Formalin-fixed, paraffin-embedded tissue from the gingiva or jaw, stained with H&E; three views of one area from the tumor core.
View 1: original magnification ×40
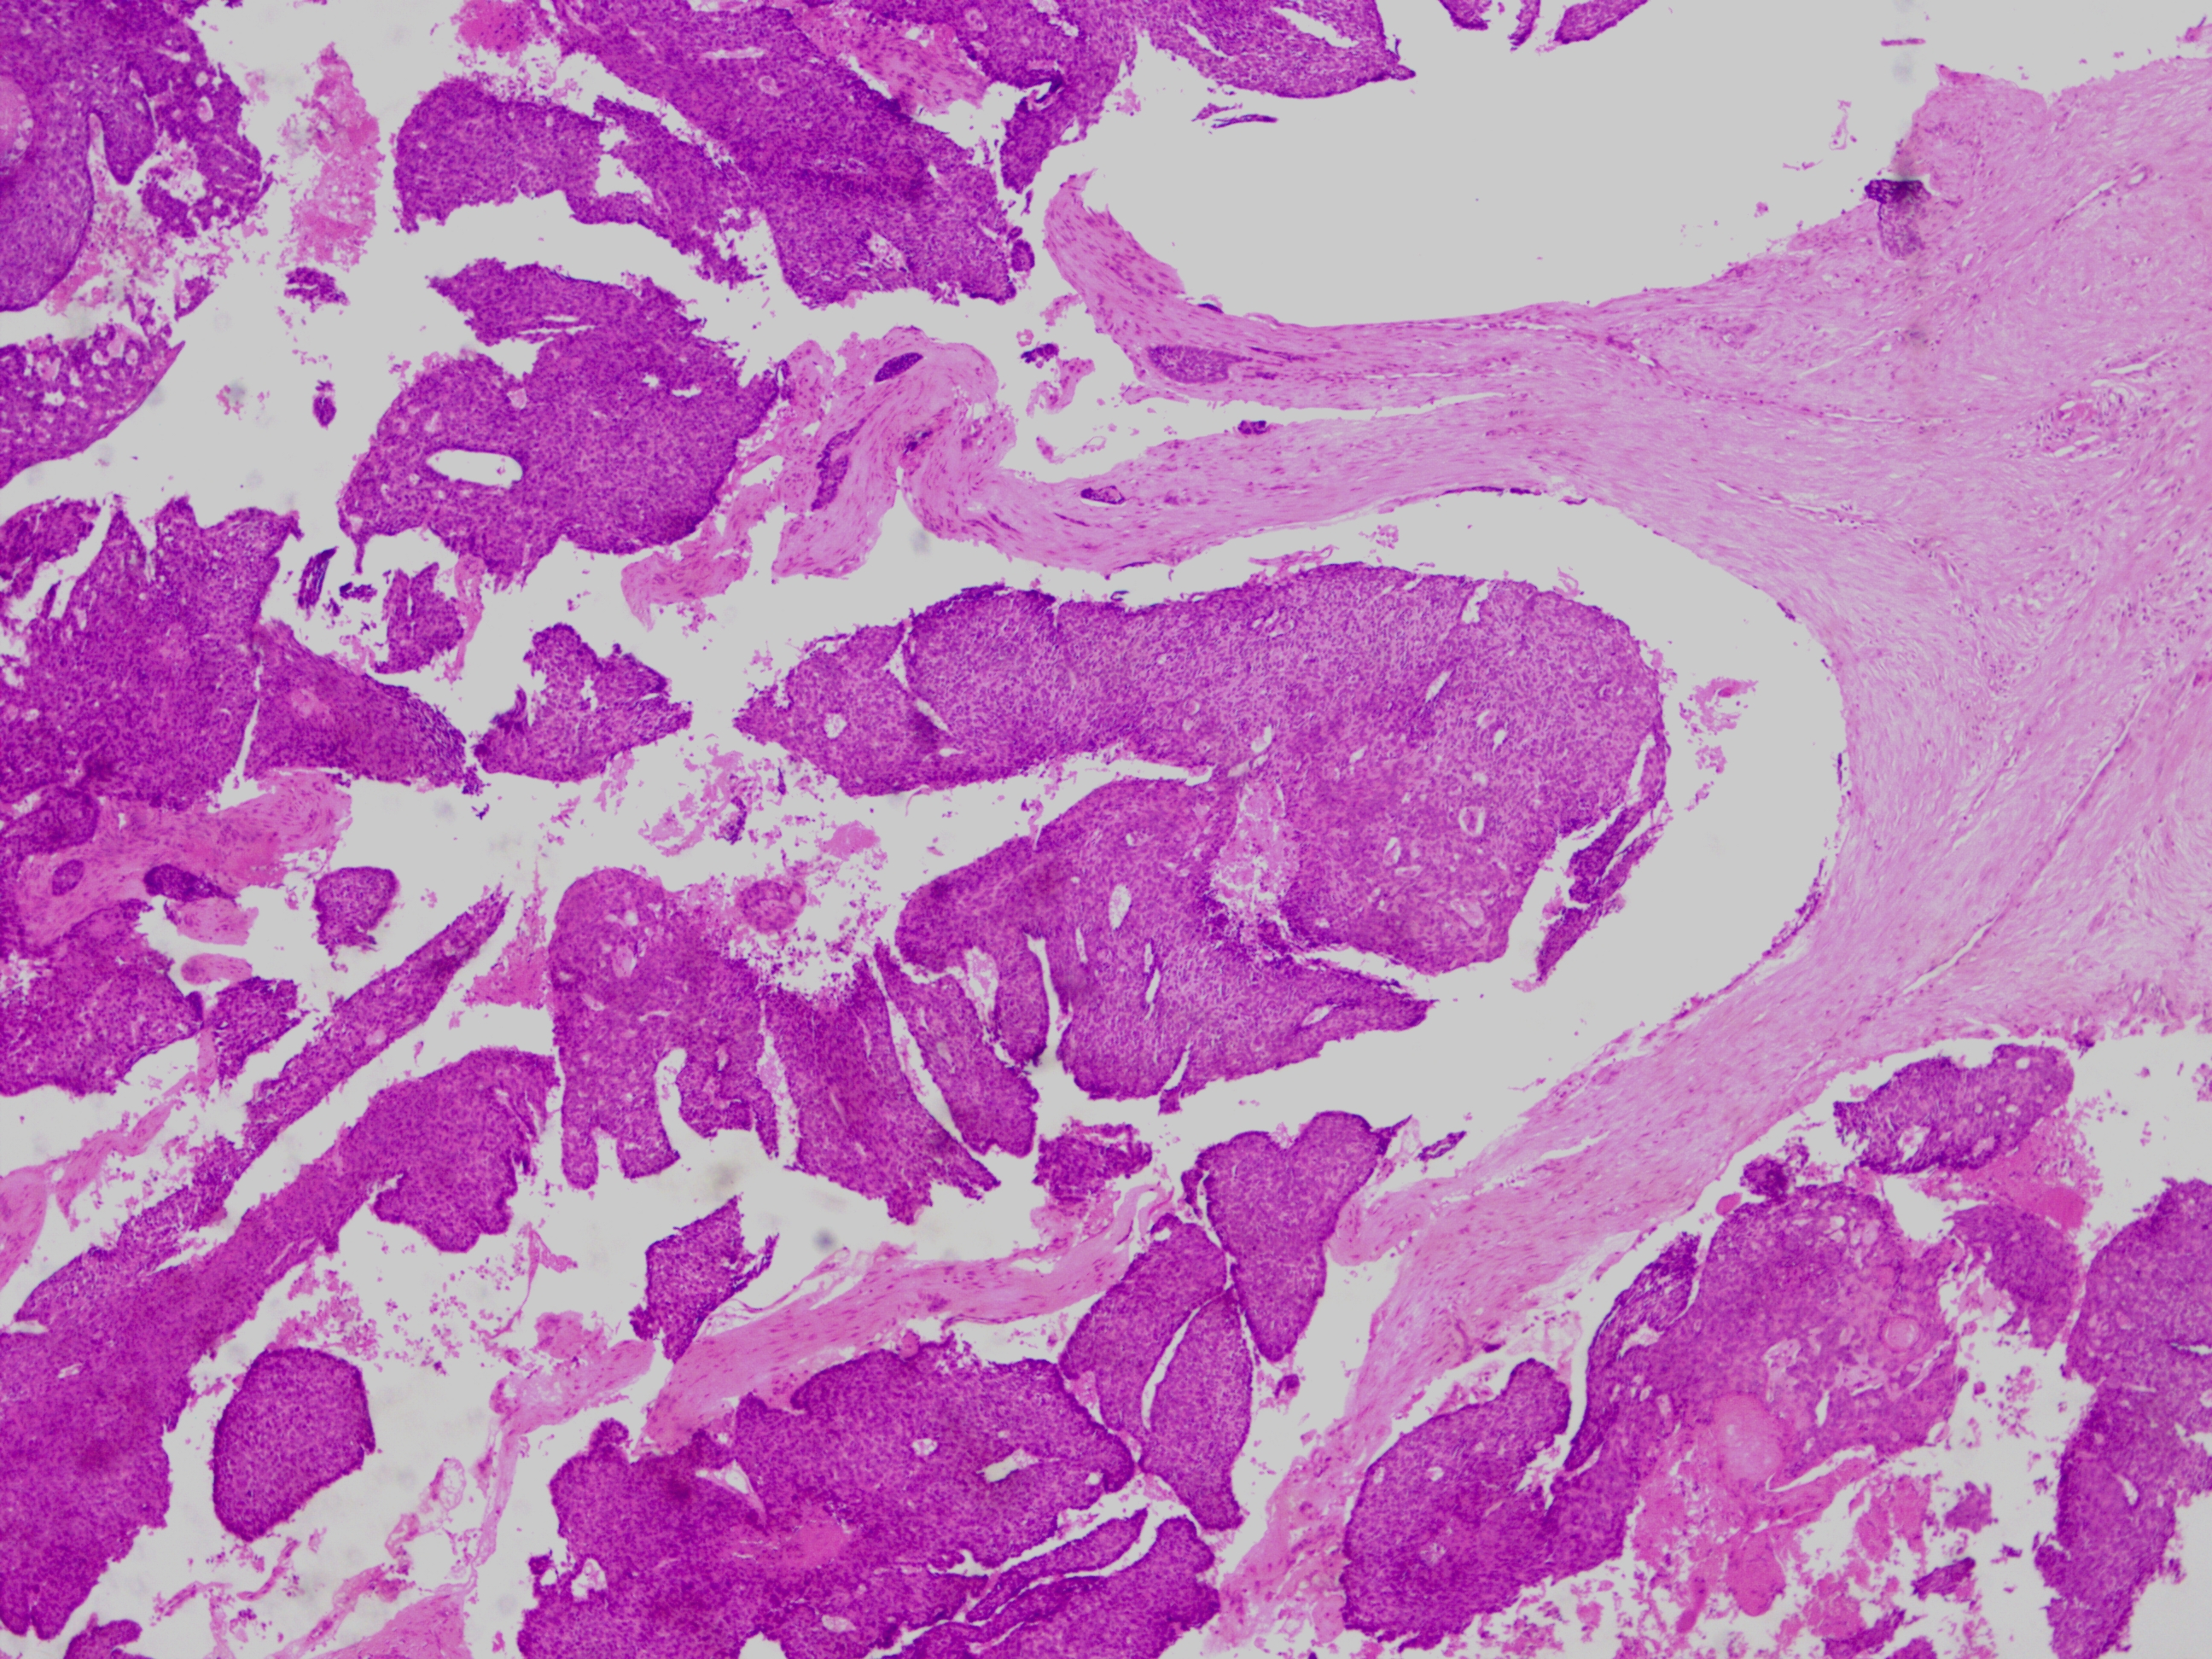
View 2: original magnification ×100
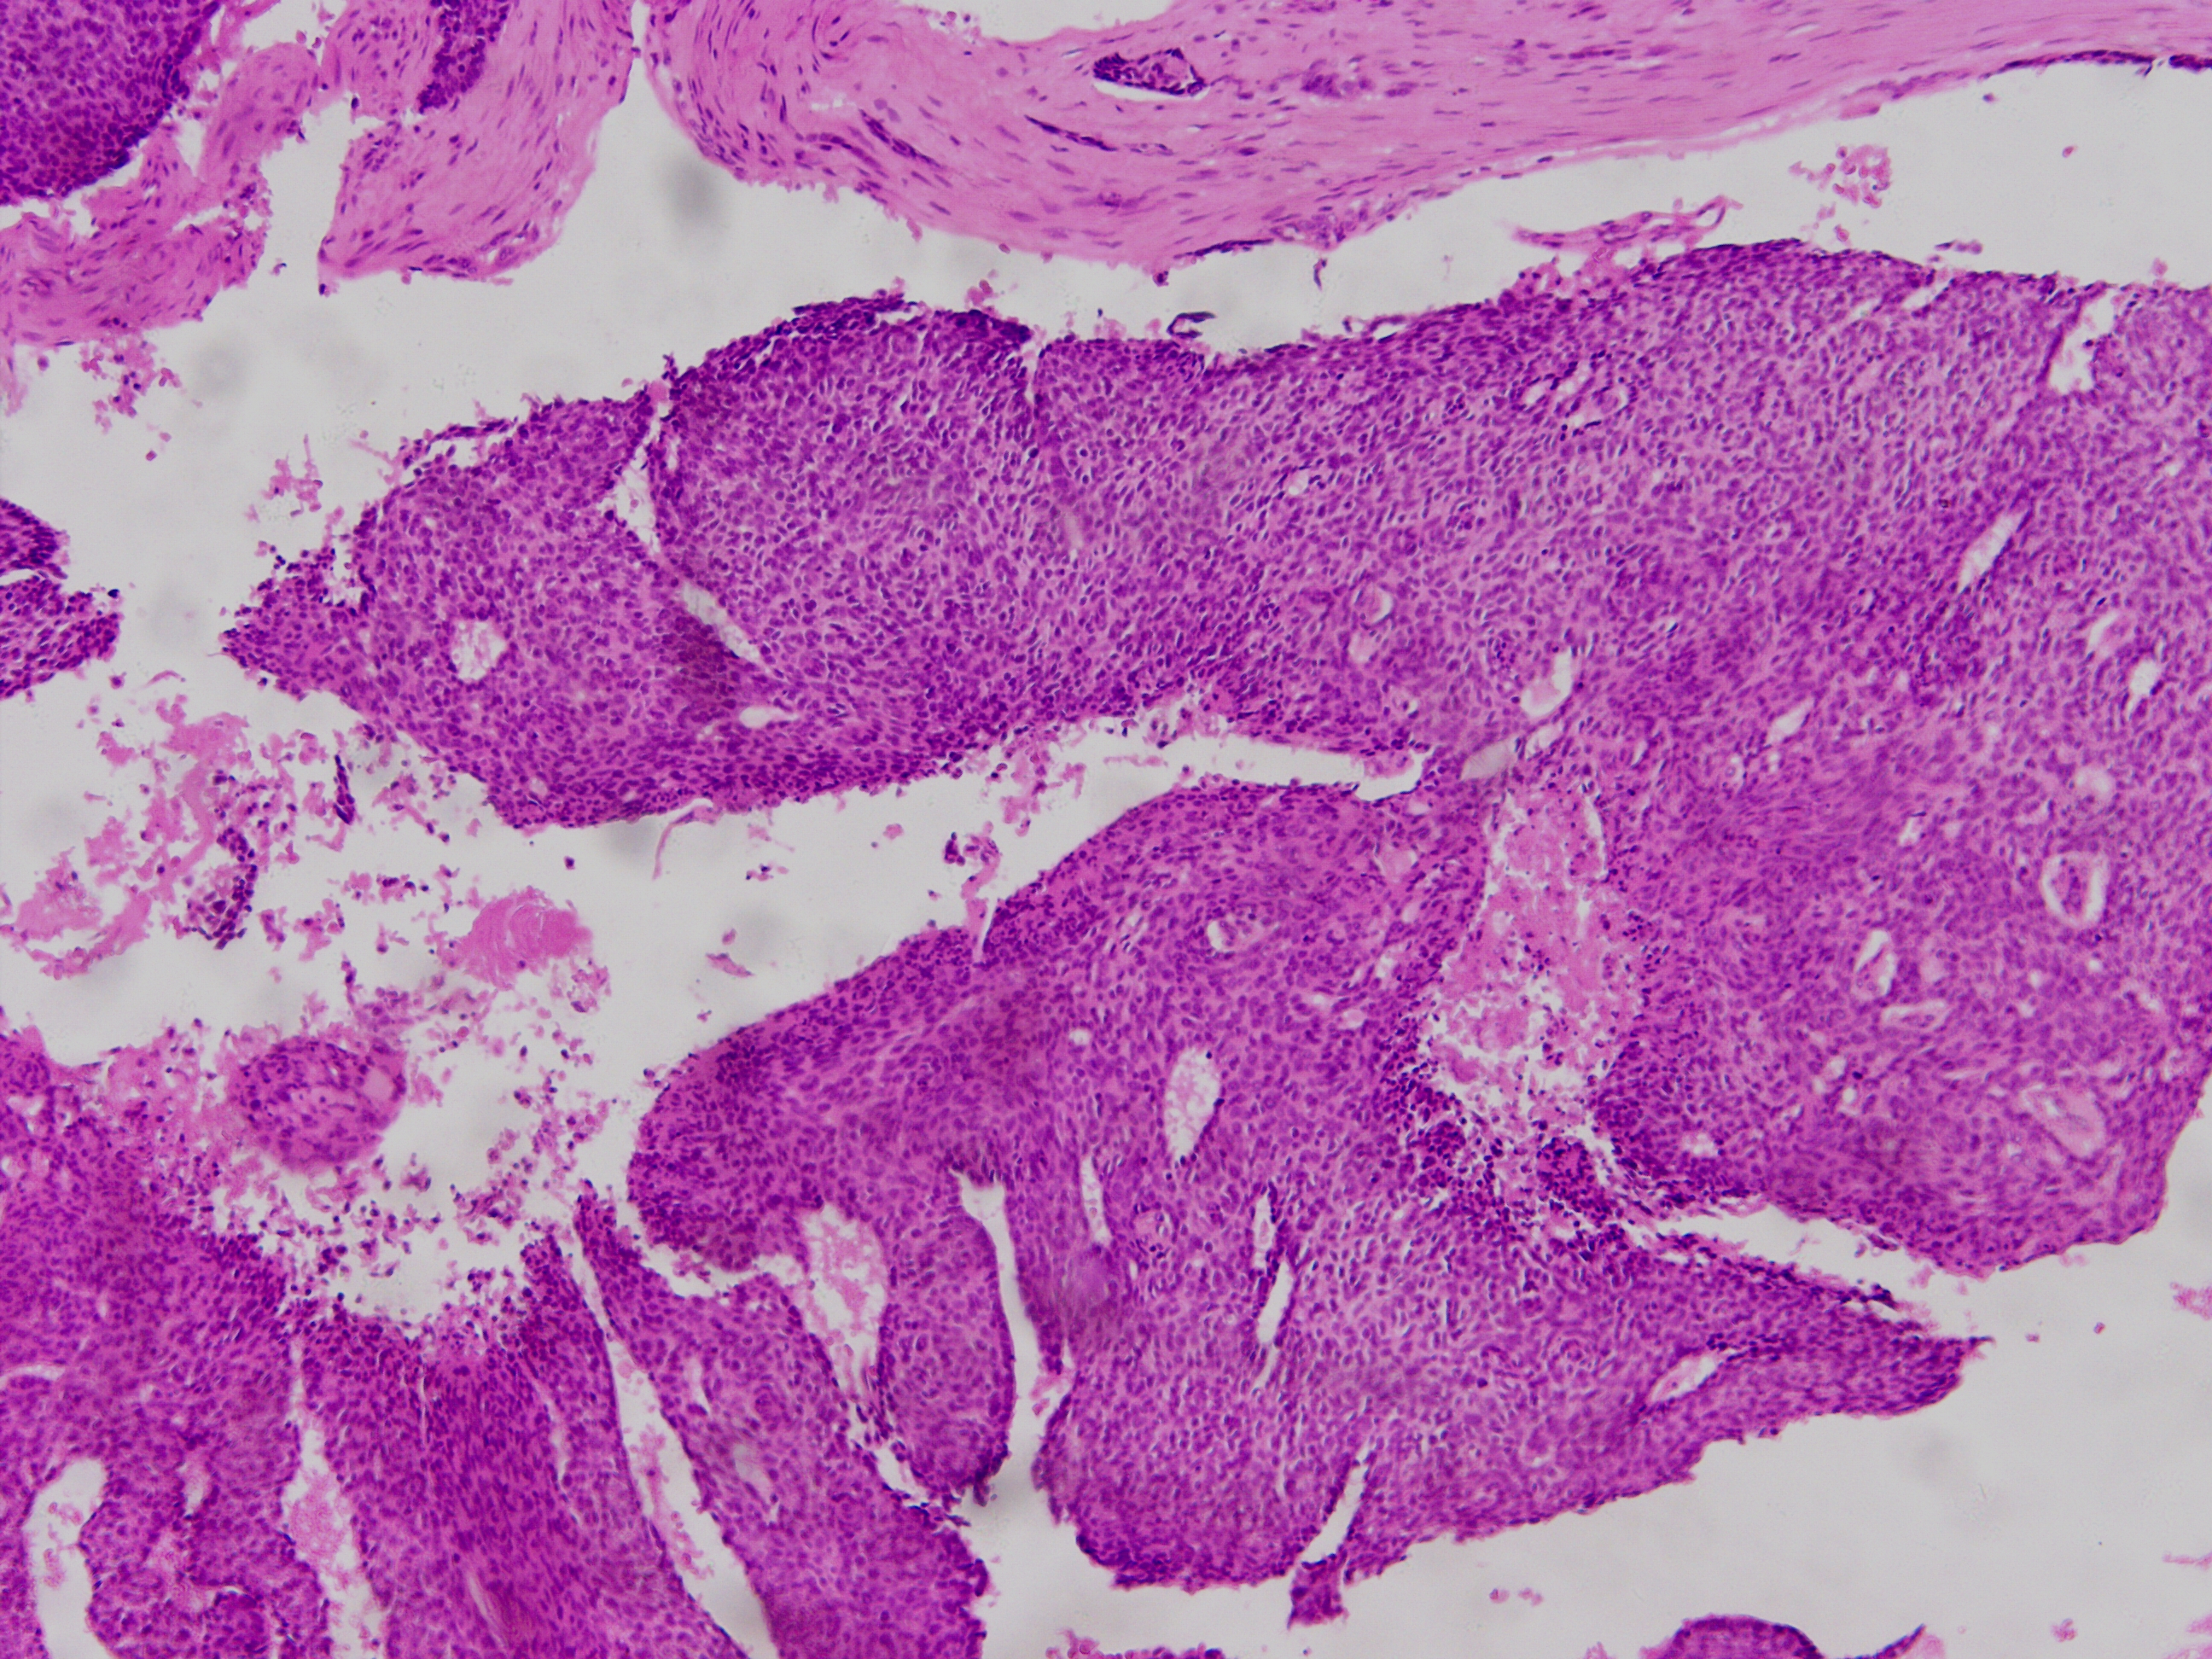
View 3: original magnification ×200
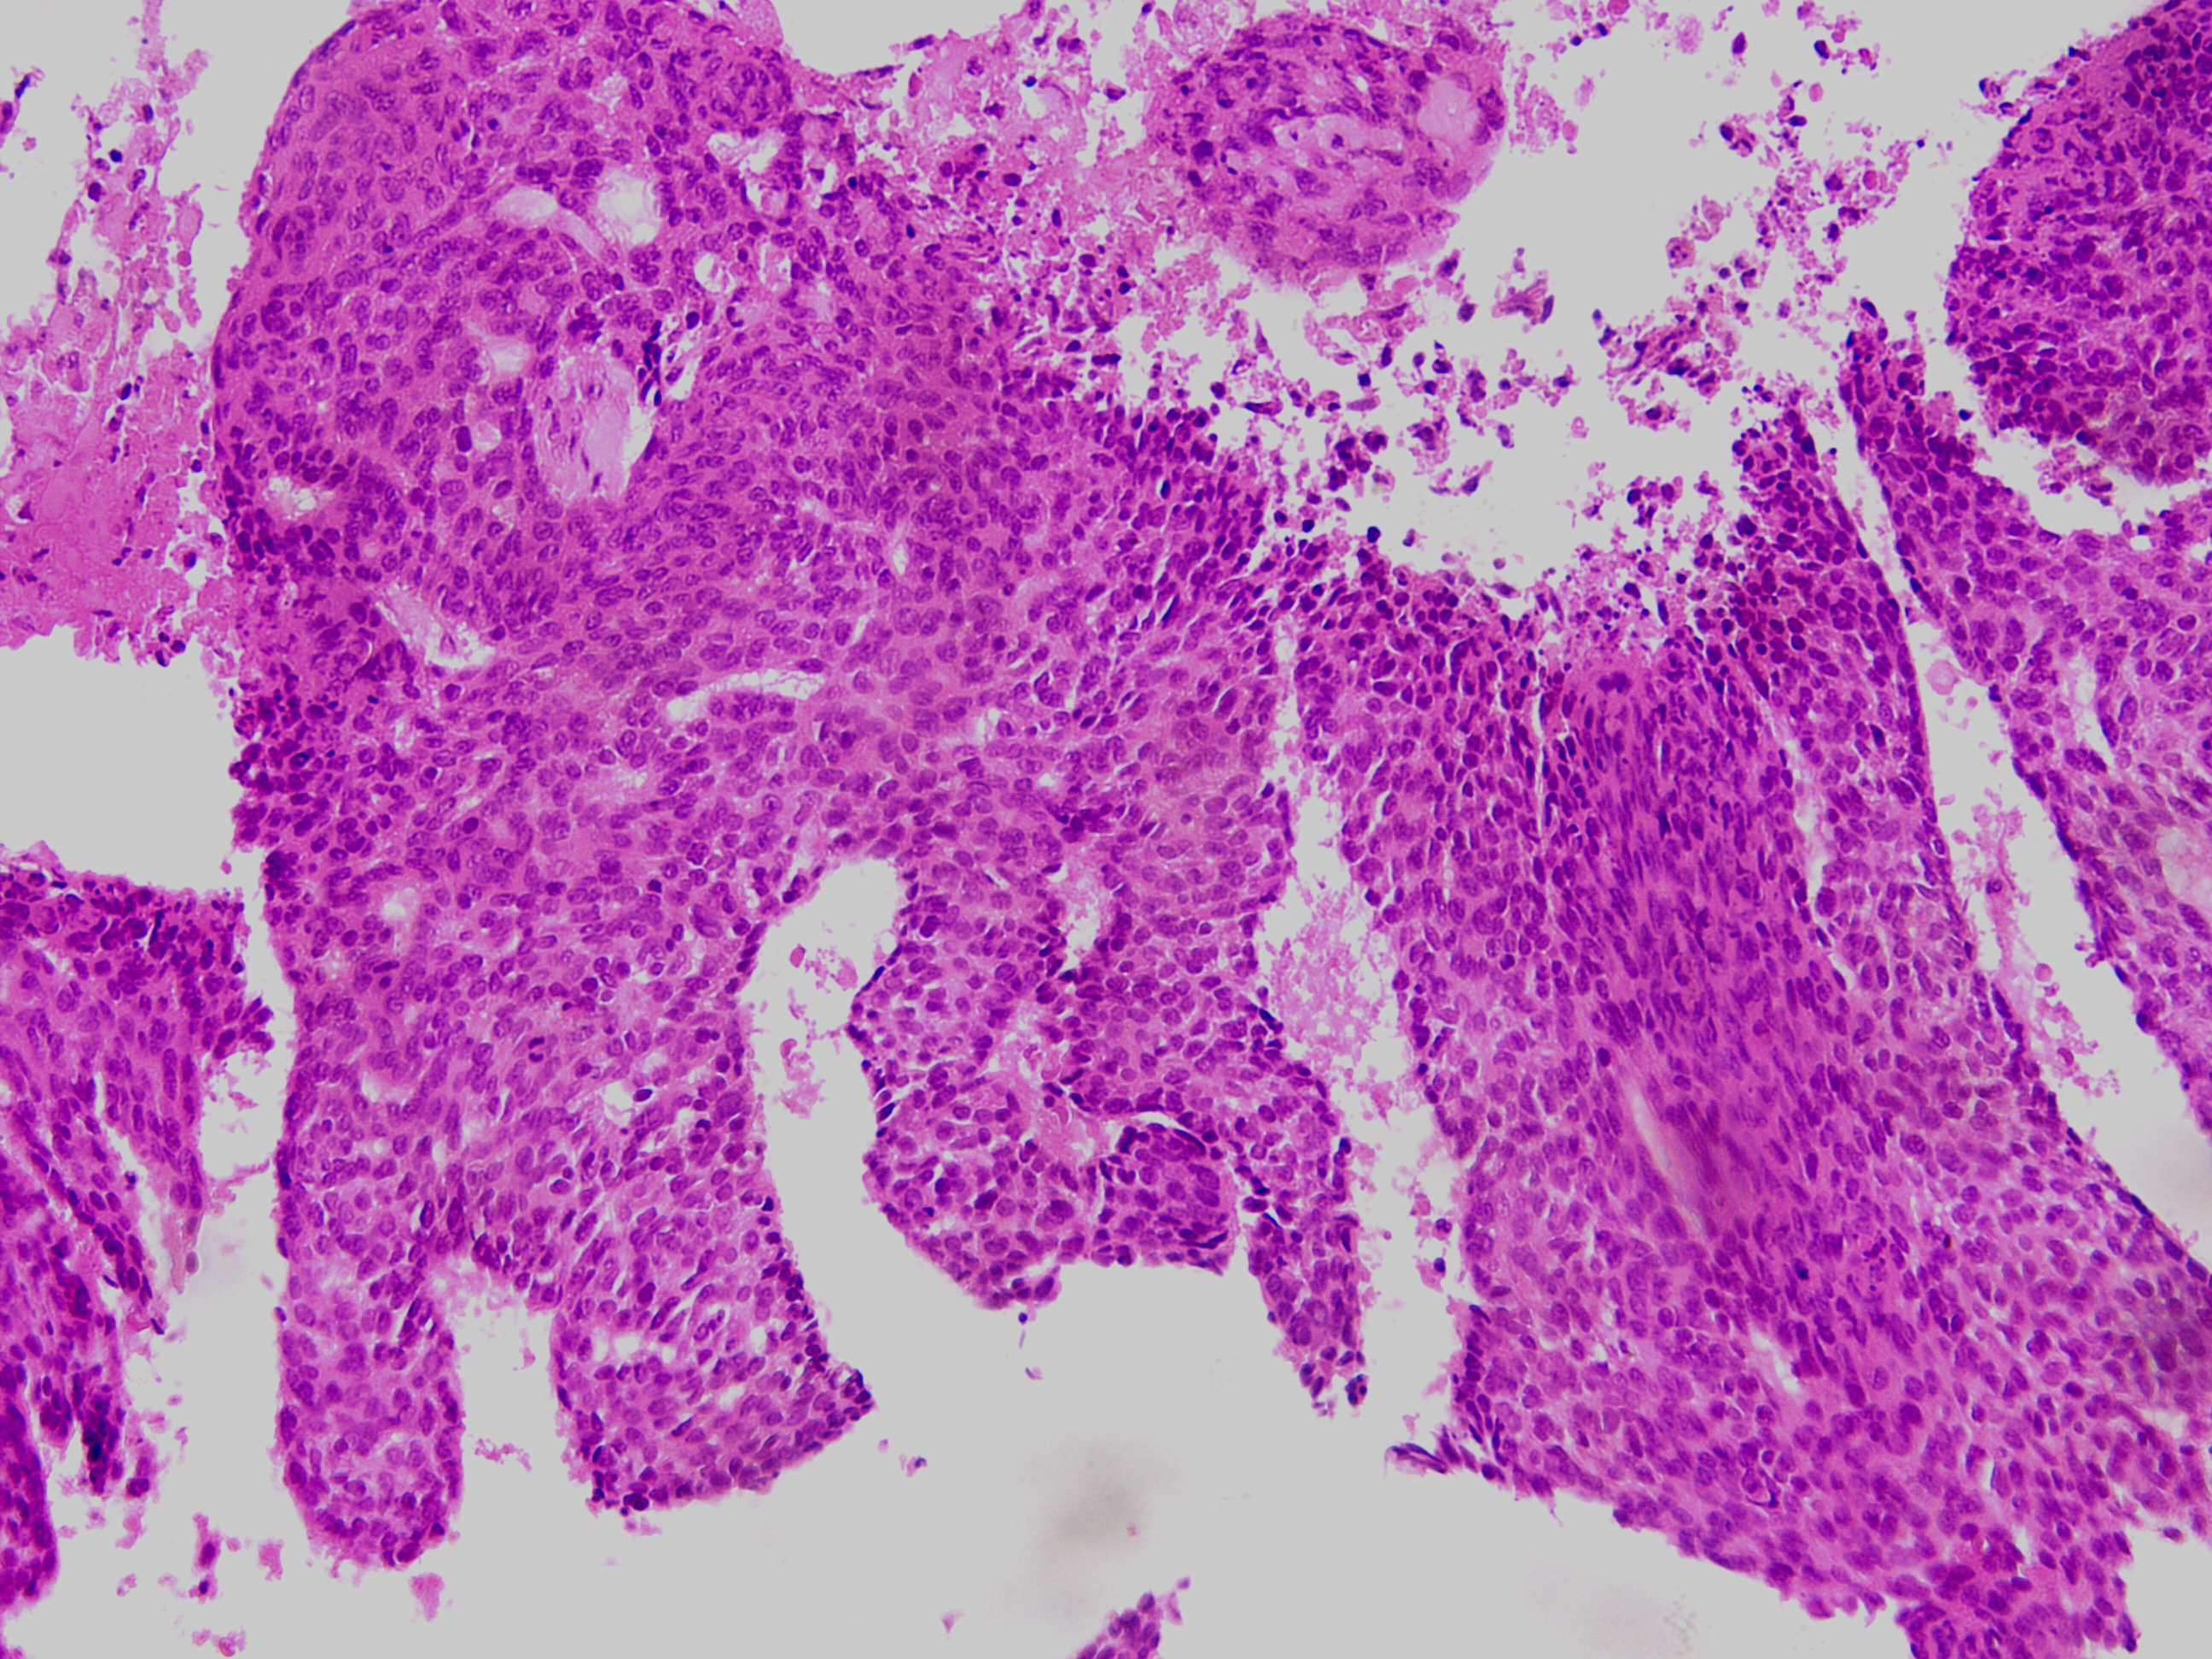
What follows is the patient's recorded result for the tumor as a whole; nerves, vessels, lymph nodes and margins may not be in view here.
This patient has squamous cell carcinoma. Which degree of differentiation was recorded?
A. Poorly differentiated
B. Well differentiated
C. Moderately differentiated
Poorly differentiated (option A).
The record notes perineural invasion (PNI). The record shows no vascular invasion or lymph node metastasis. The resection margin was clear of tumor.